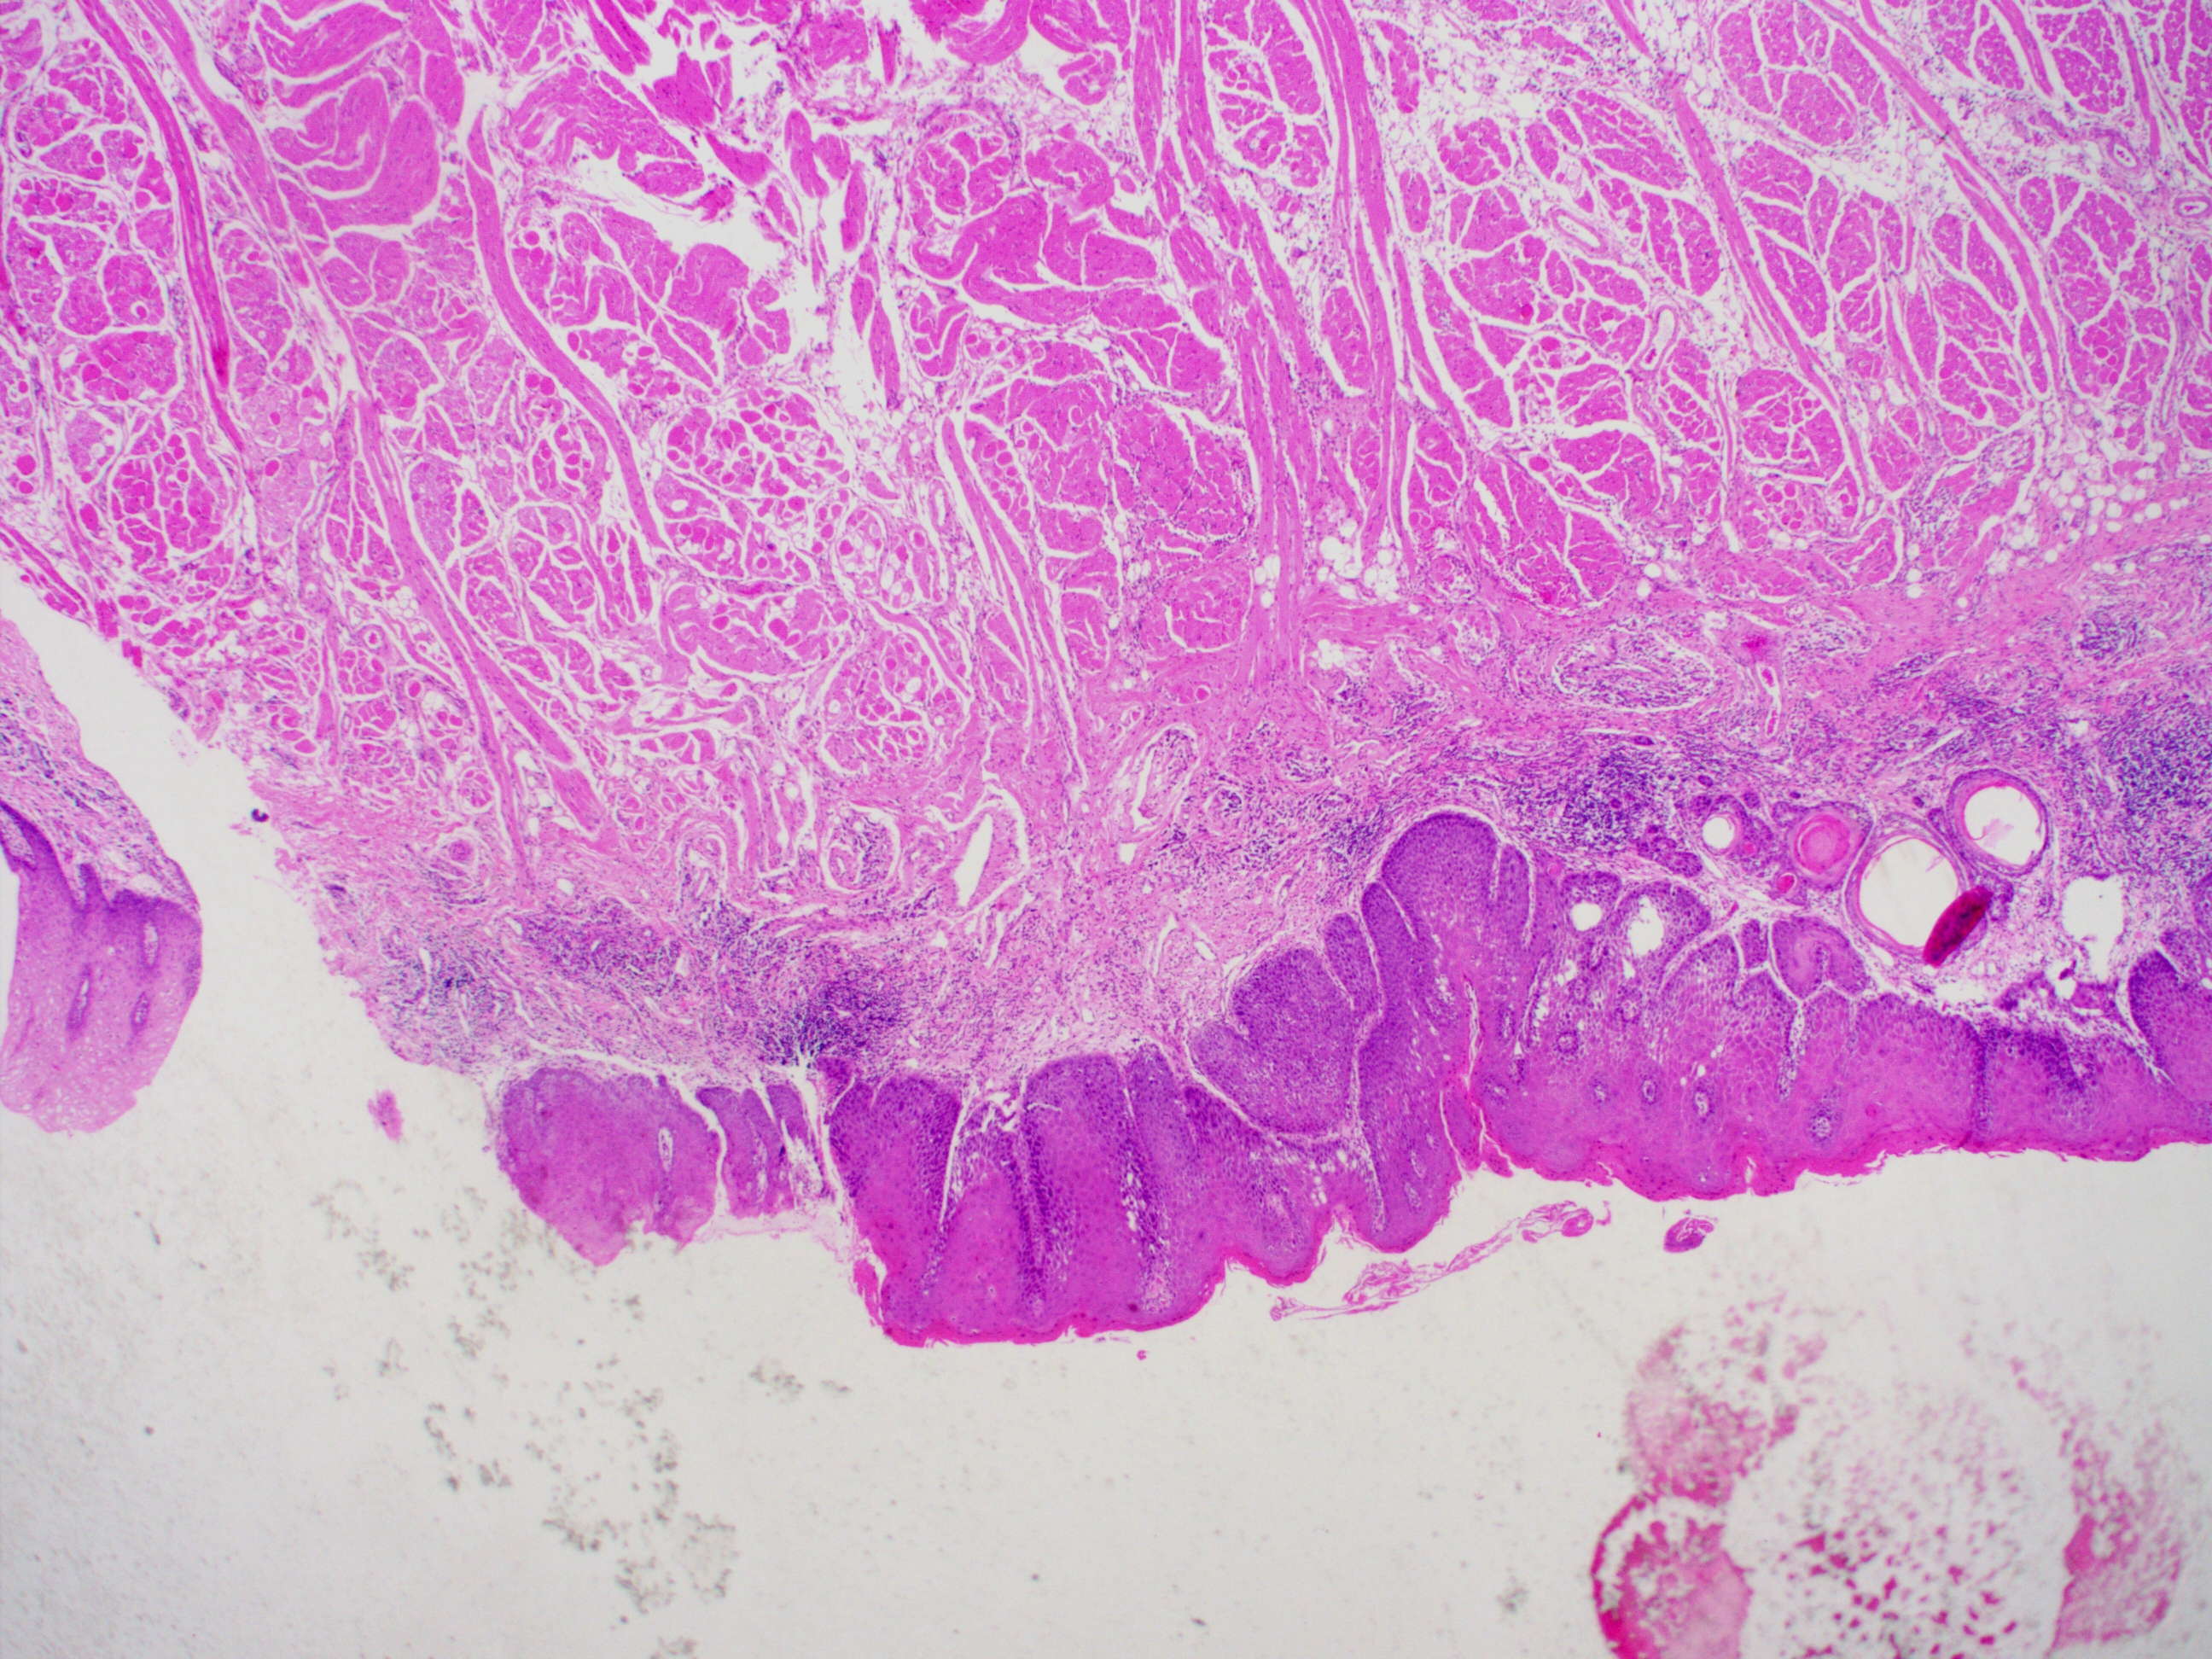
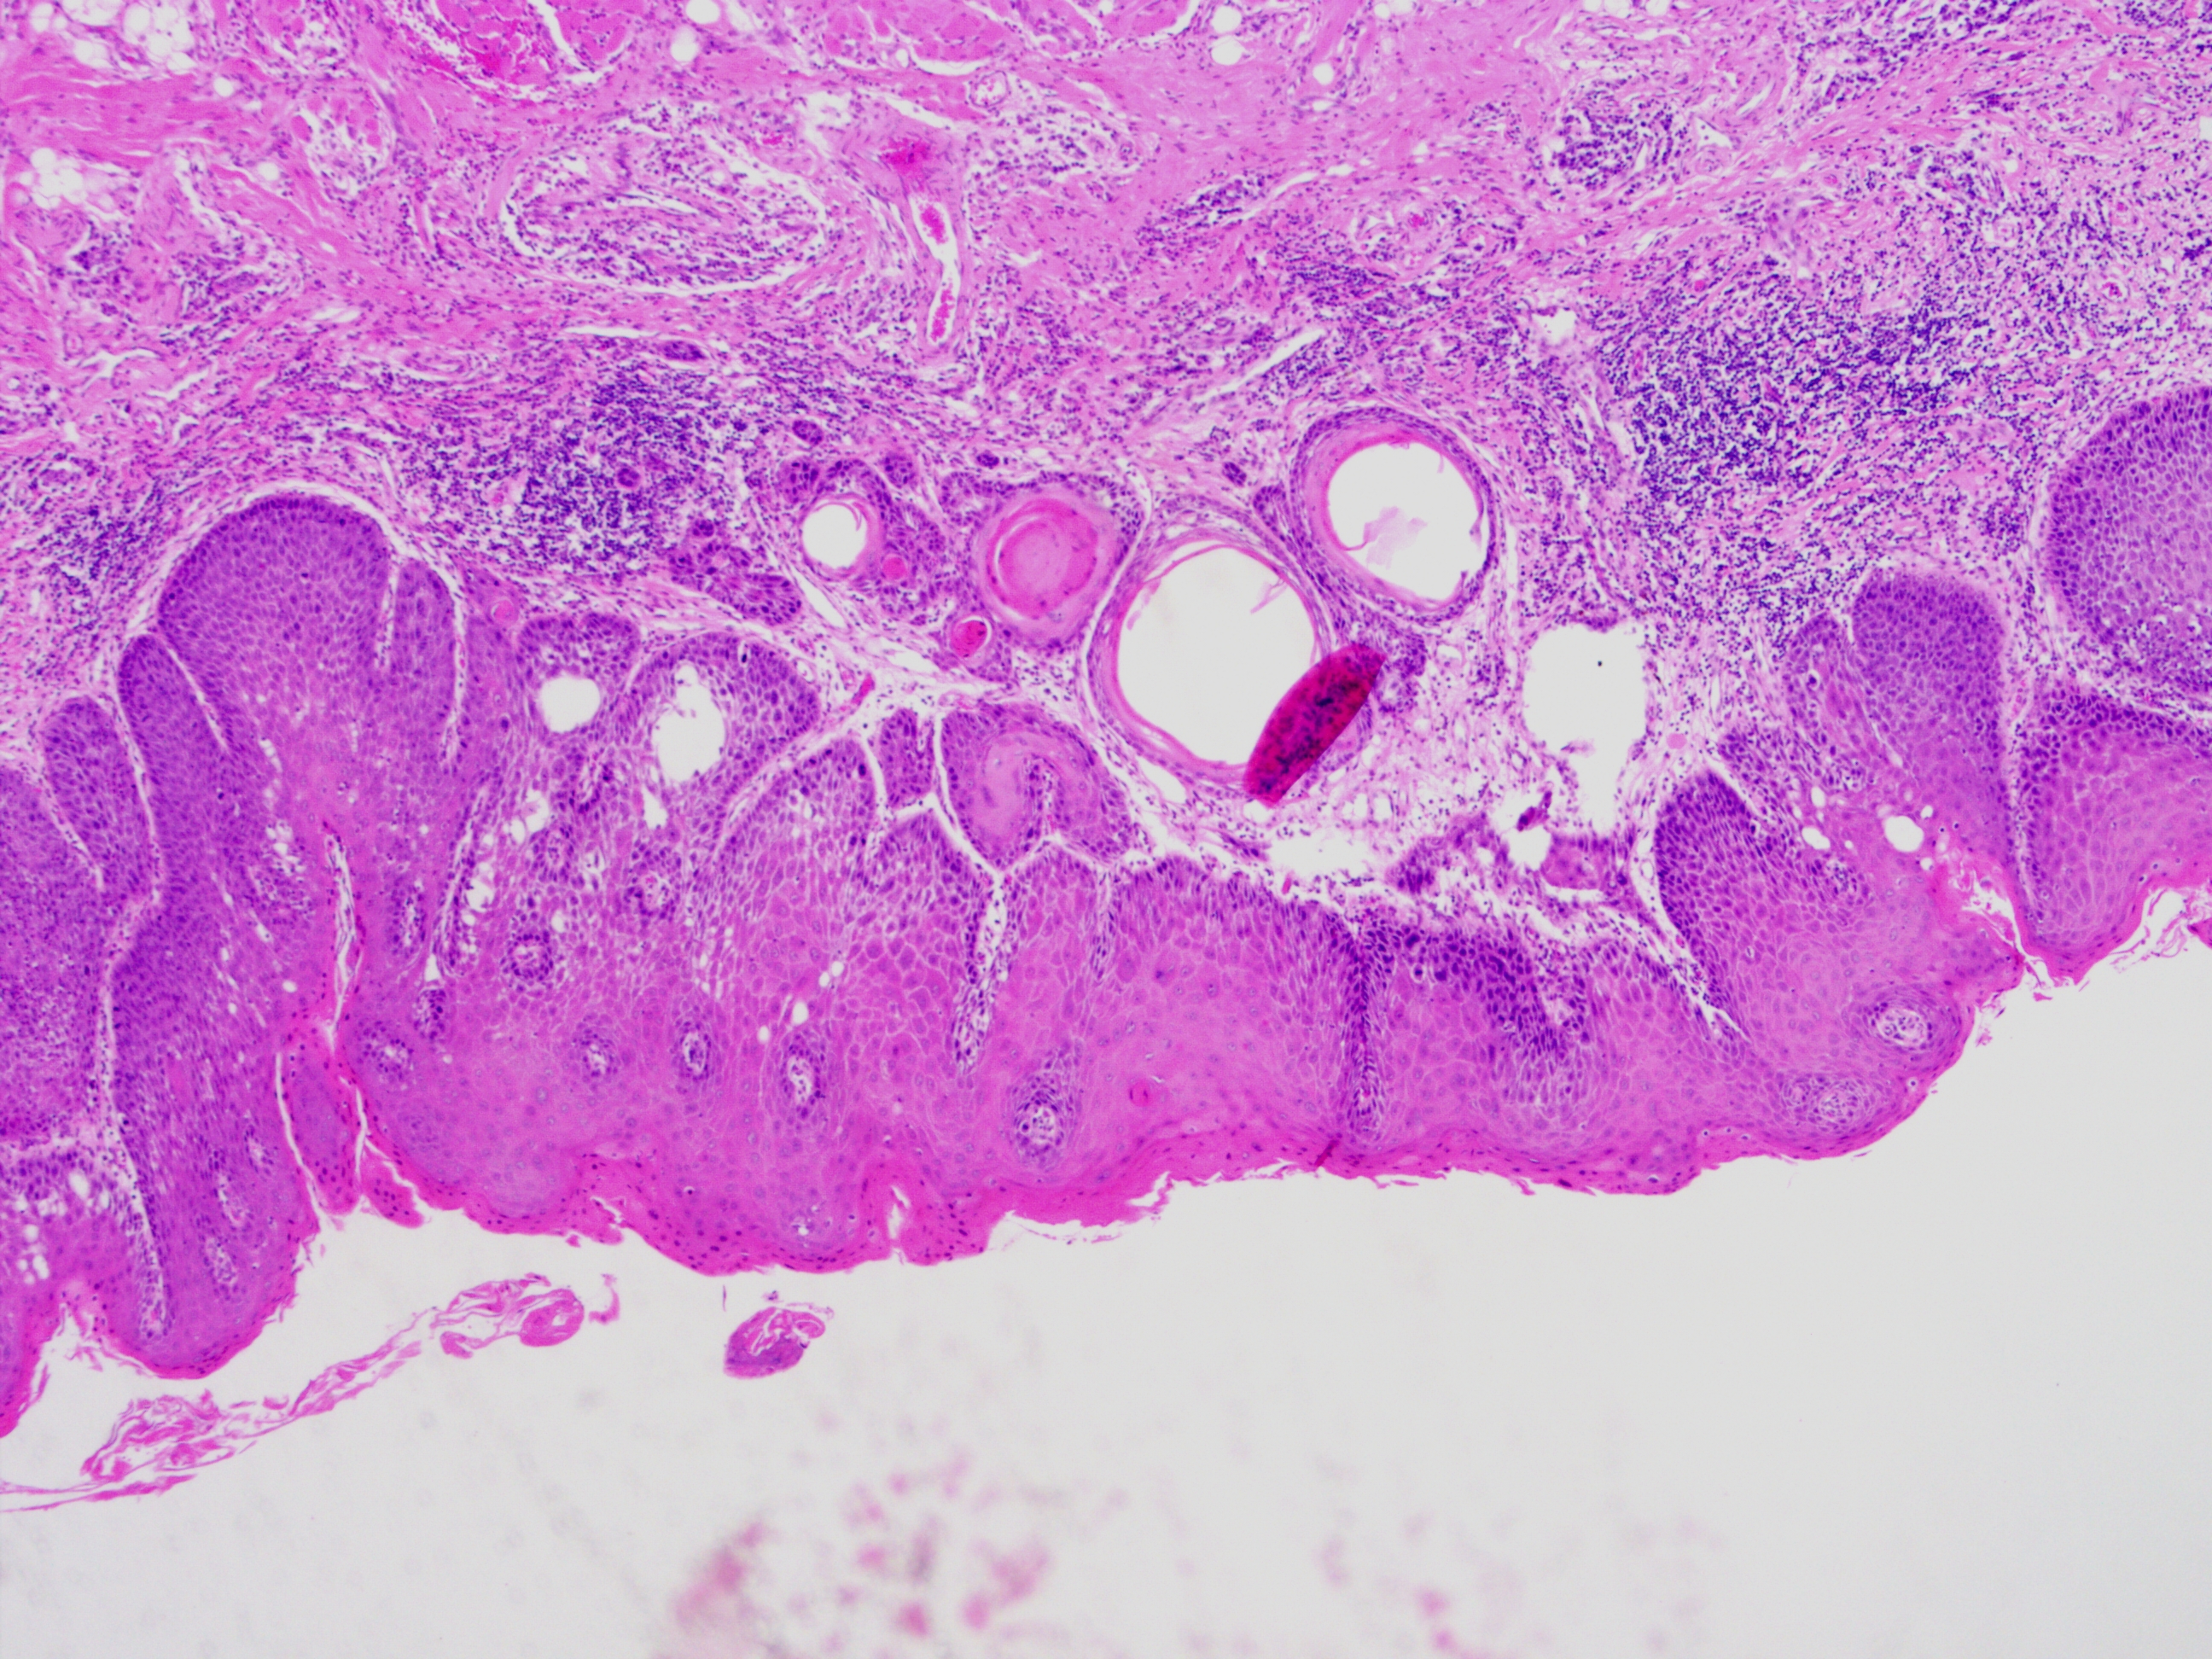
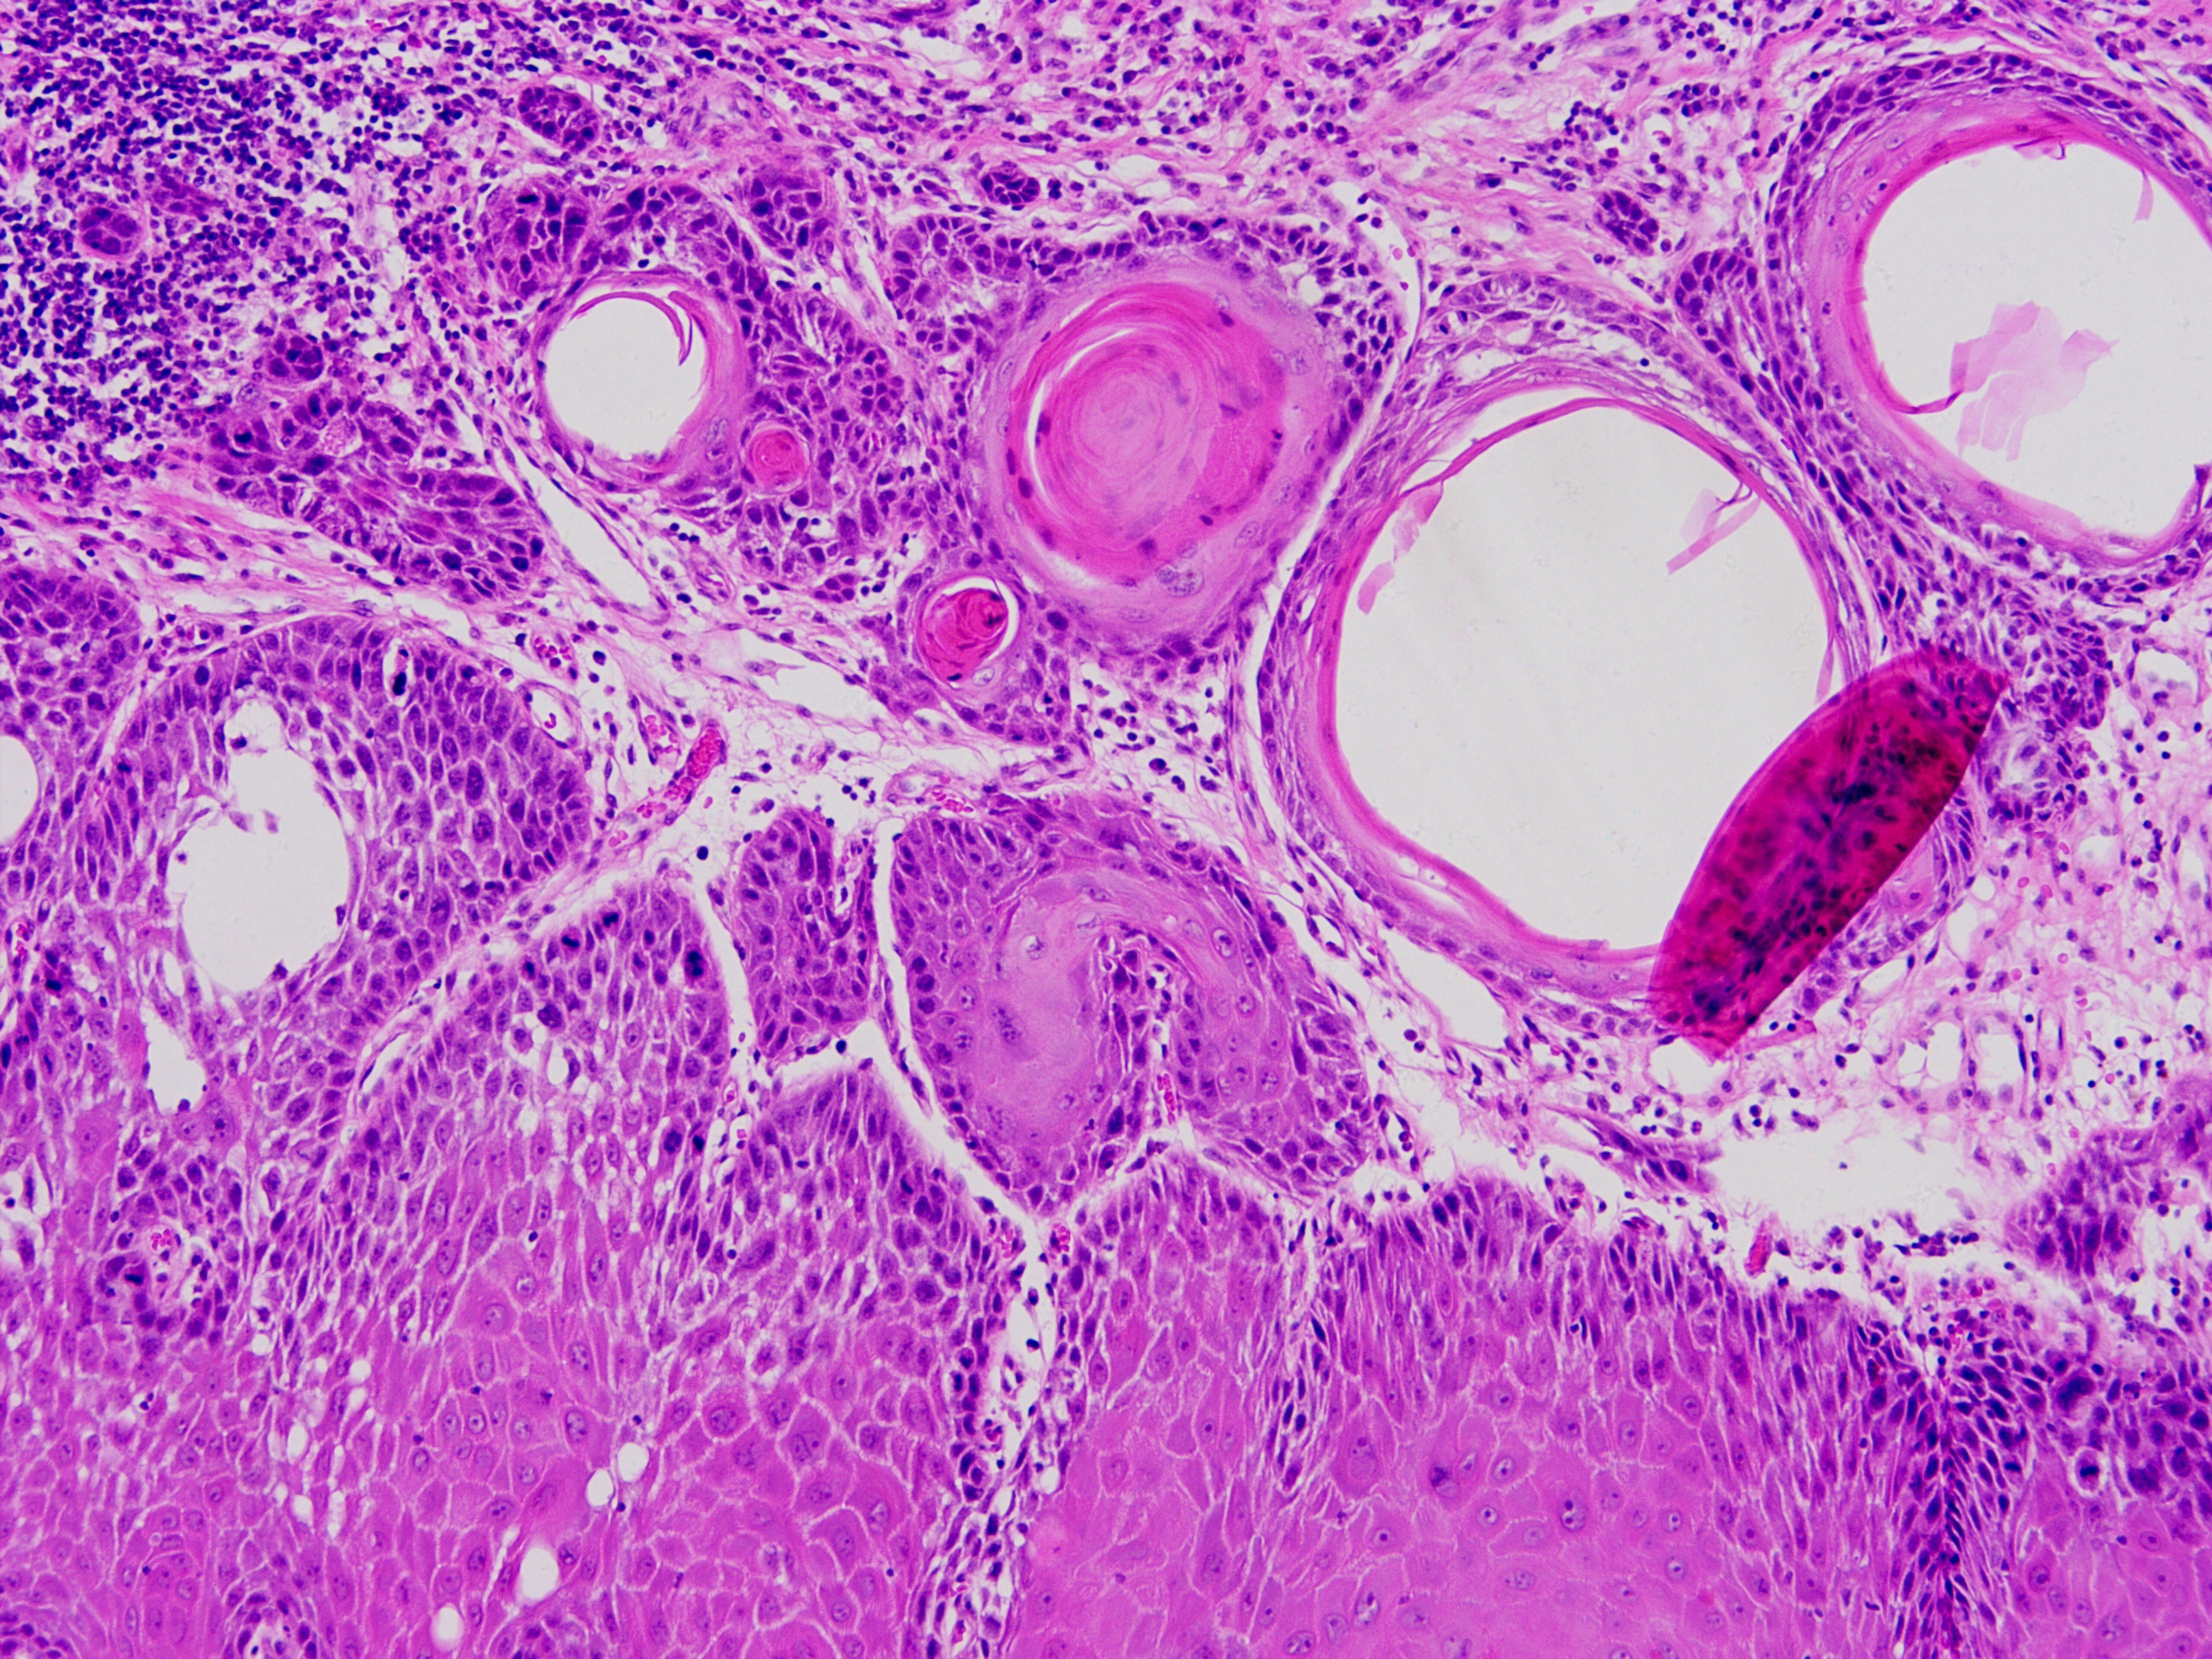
Histology of a lesion of the tongue (H&E). The pathologist photographed the tumor at ×20, ×40 and ×100, in that order.
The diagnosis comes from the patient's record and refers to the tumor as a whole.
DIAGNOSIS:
Oral squamous cell carcinoma.